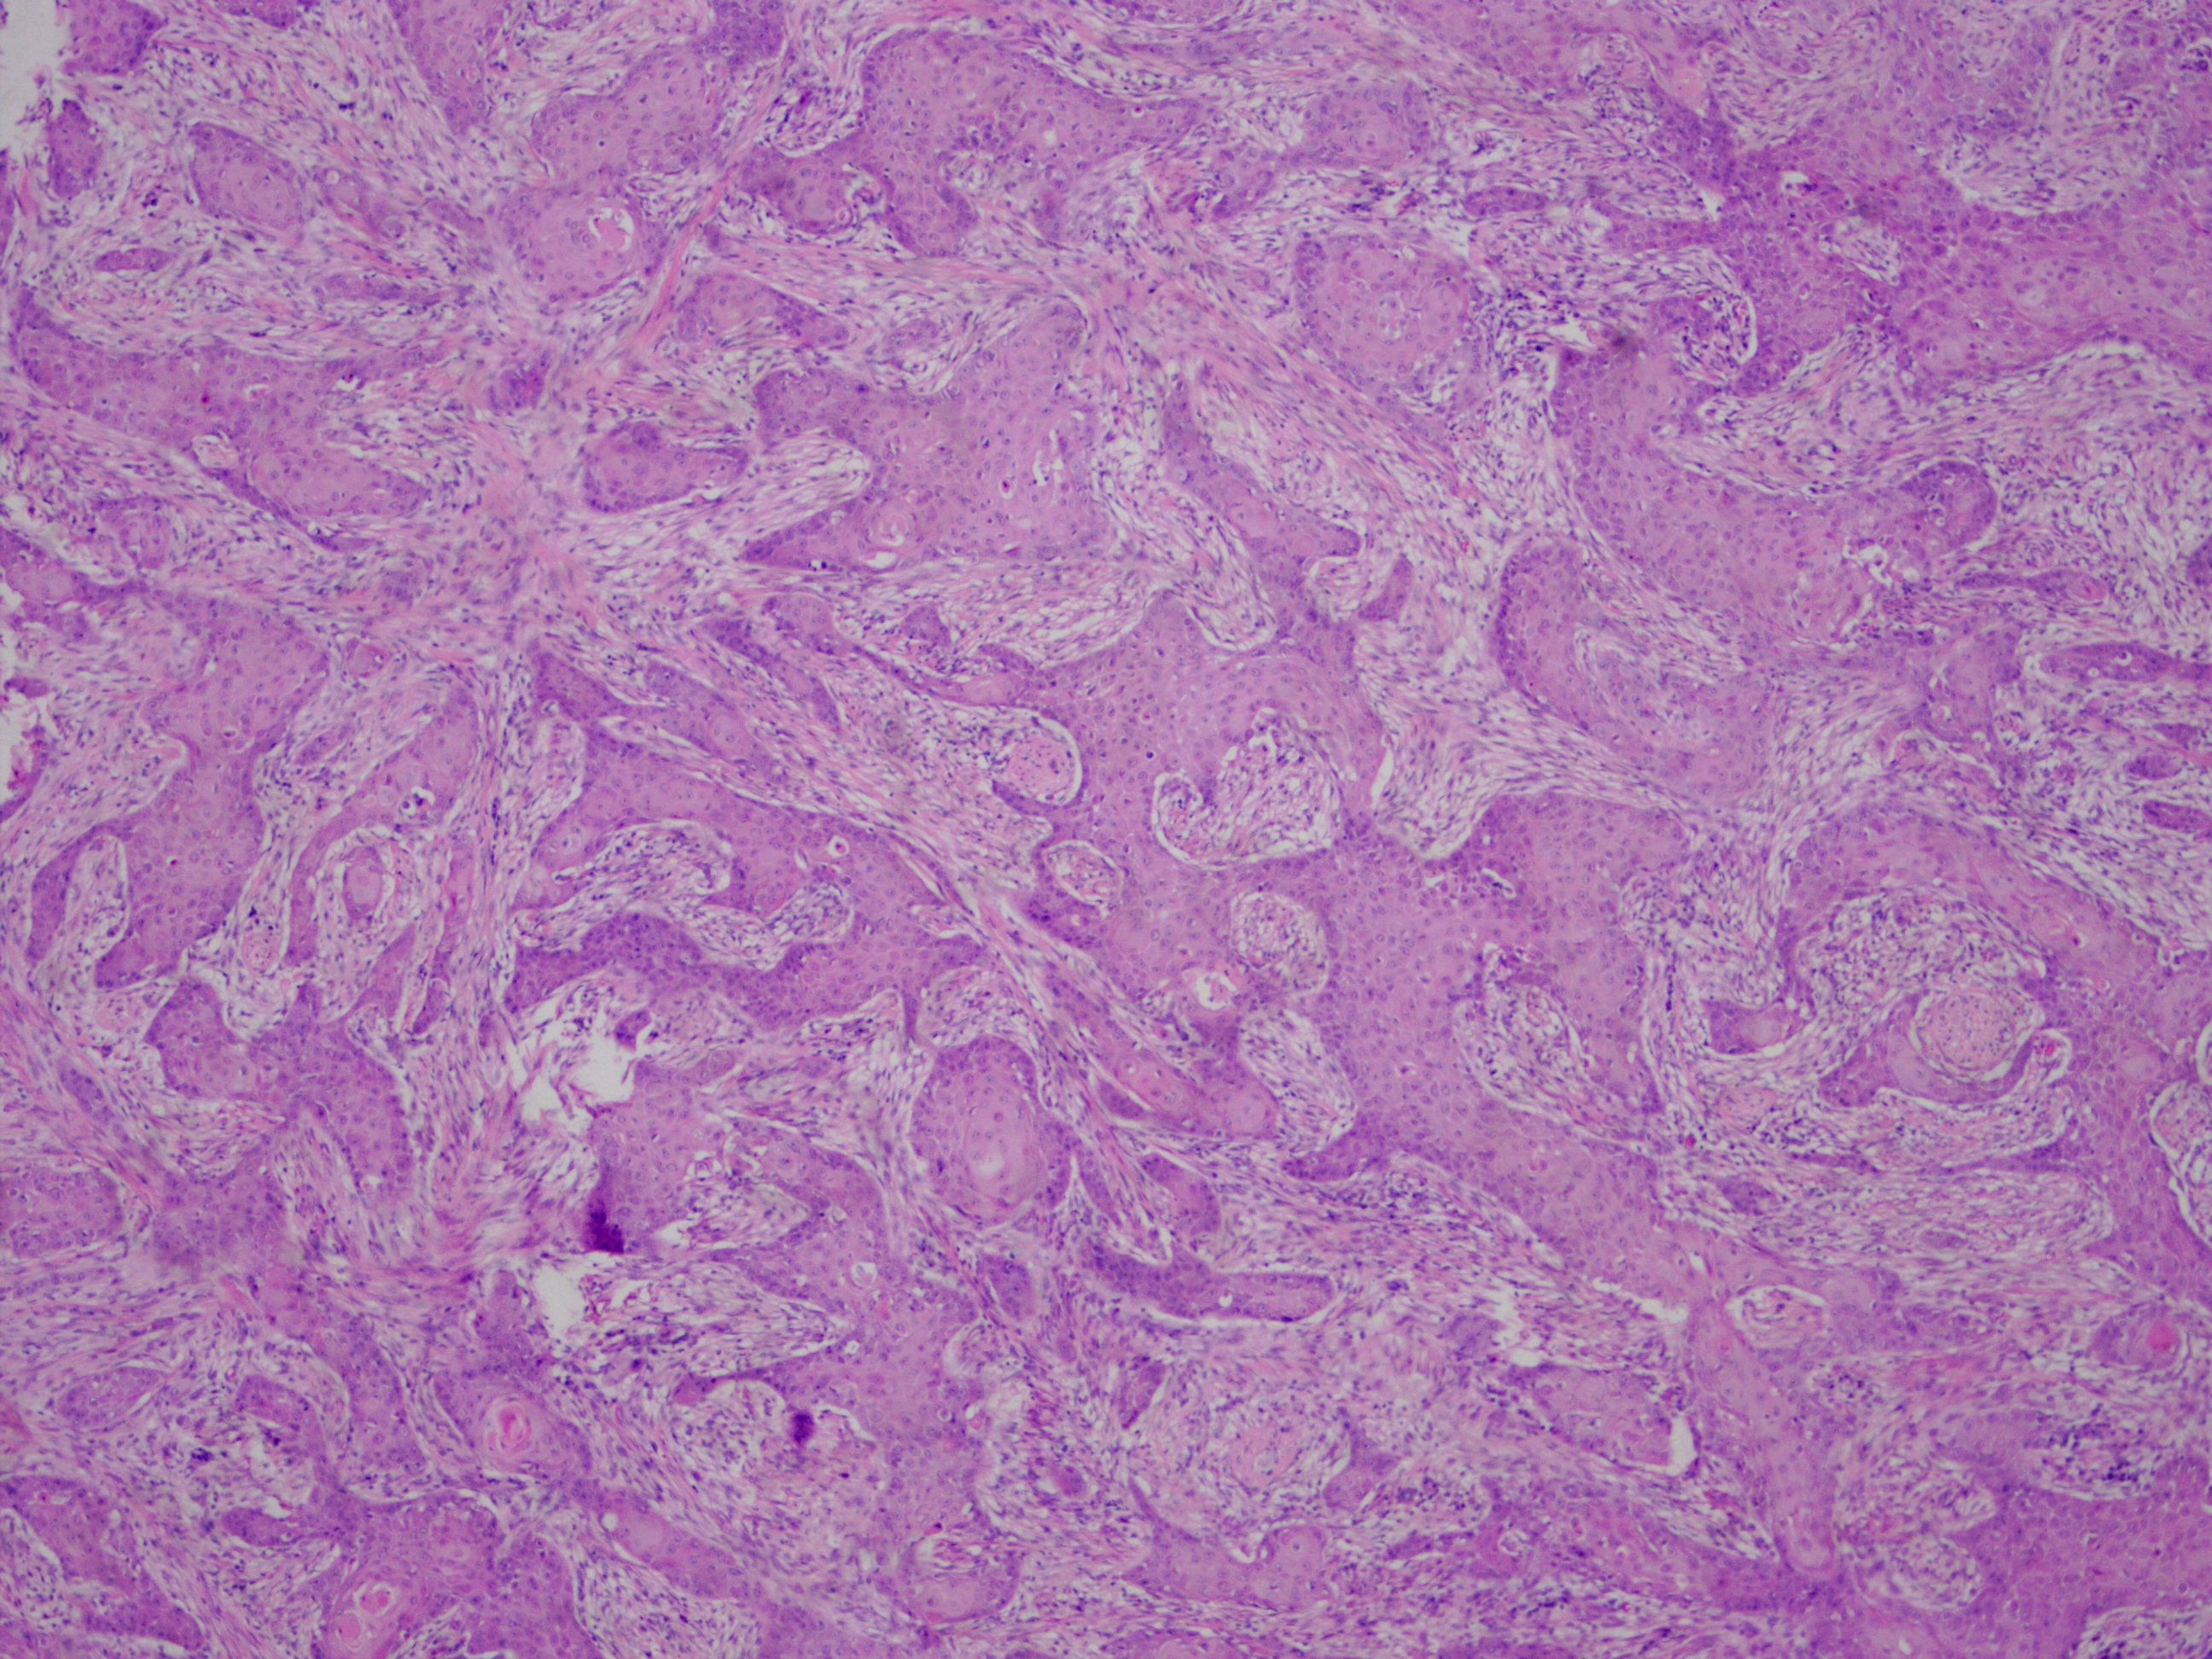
Image 1: H&E stain, original magnification x40.
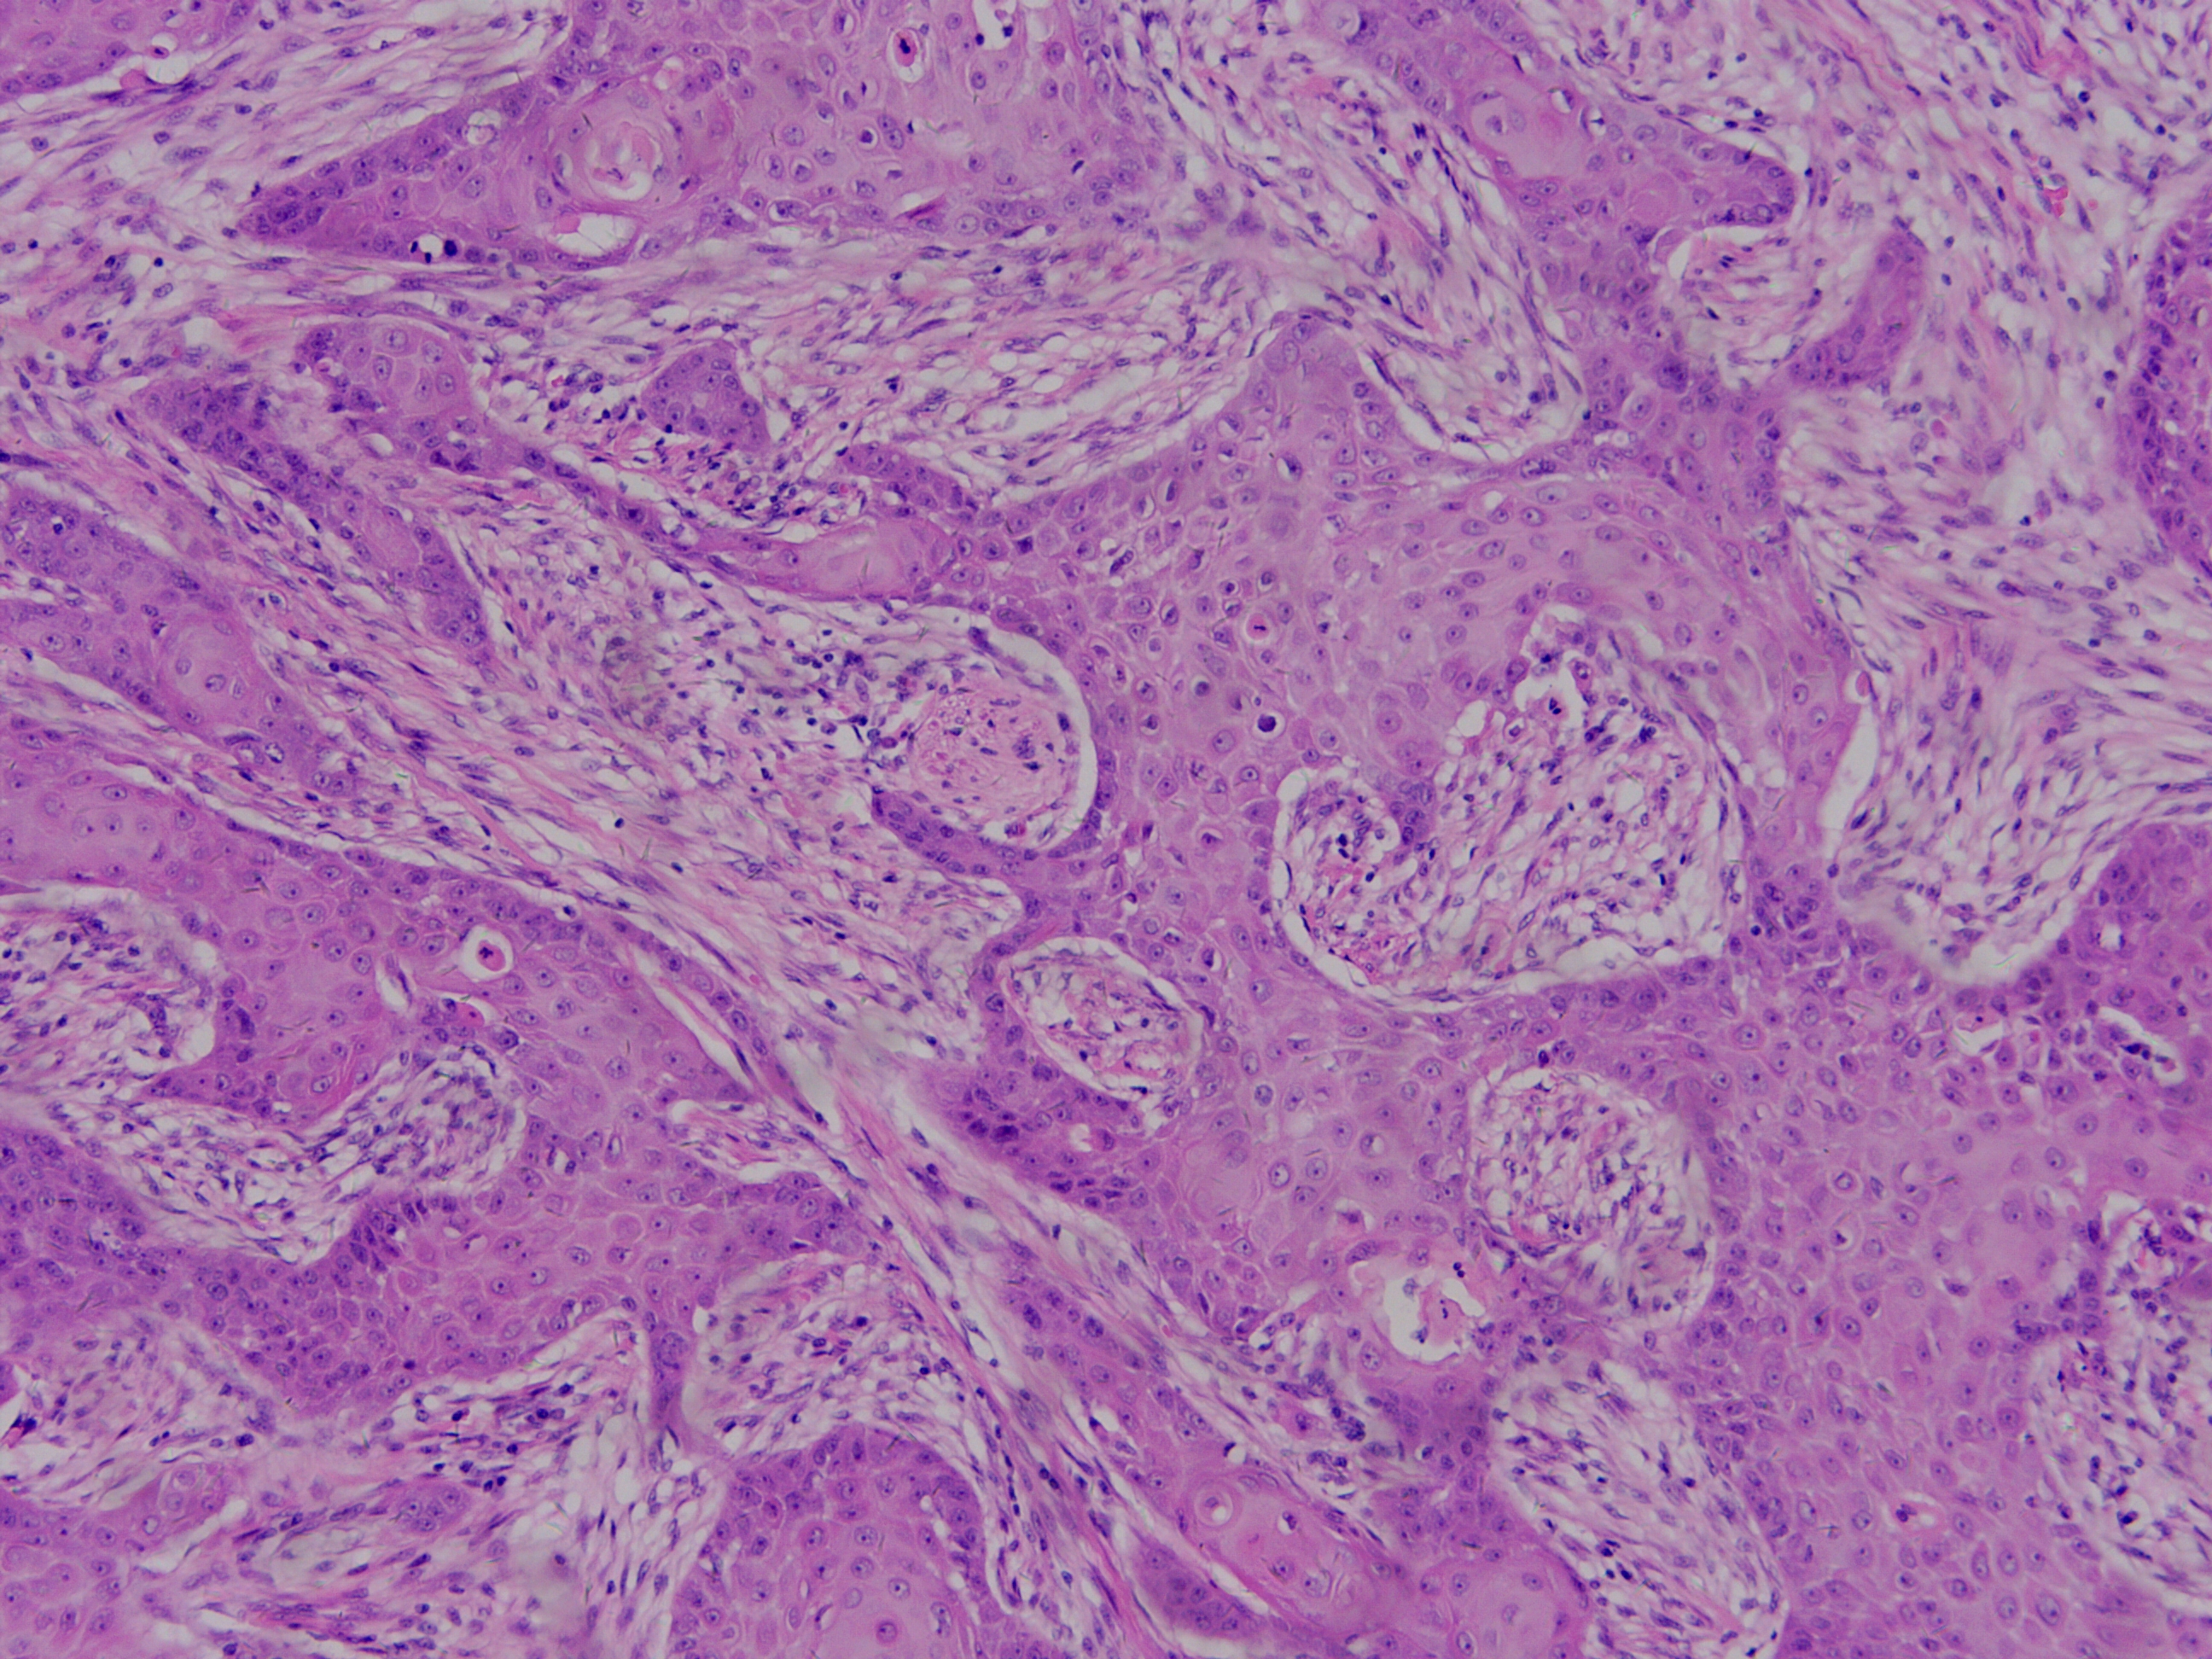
Image 2: H&E stain, original magnification x100.
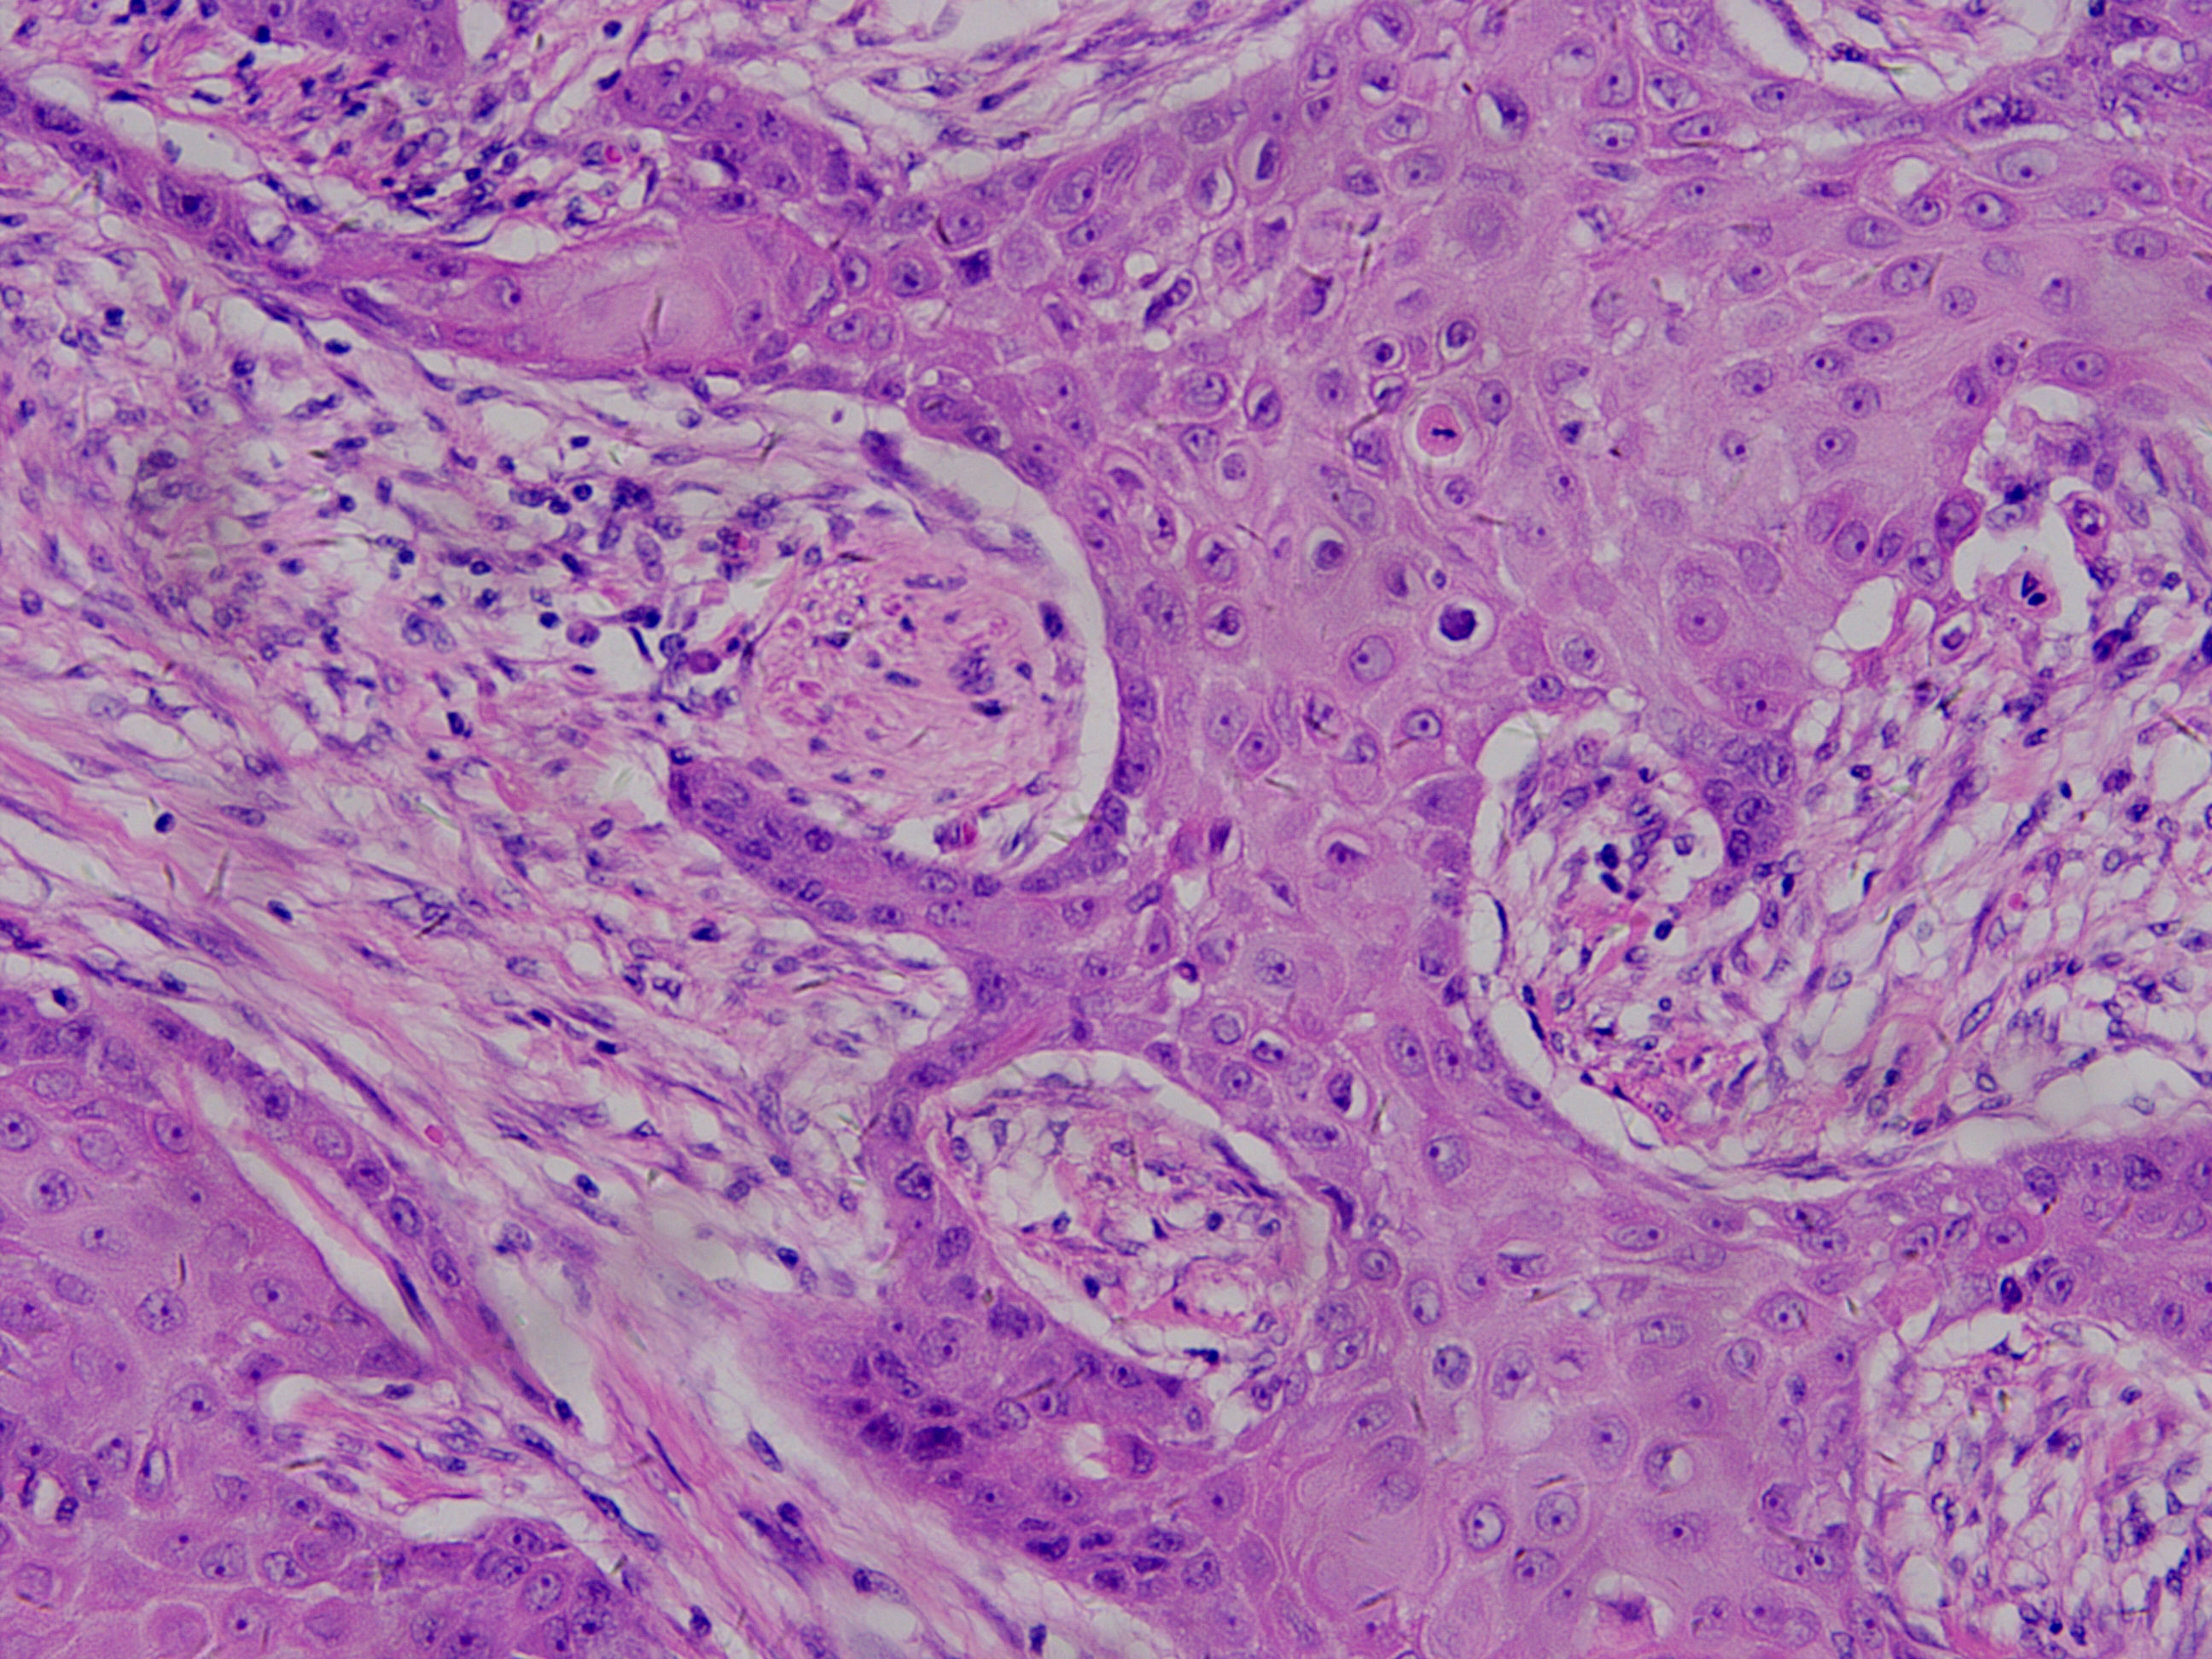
Image 3: H&E stain, original magnification x200.
Light microscopy, hematoxylin and eosin stain, tissue from the tongue. In view is the center of the lesion.
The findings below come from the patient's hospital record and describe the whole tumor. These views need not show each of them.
The tumor was diagnosed as moderately differentiated squamous cell carcinoma of the tongue. The record also documents perineural invasion (PNI) and metastasis to head and neck lymph nodes. The record shows no vascular invasion. The resection margin was clear of tumor.